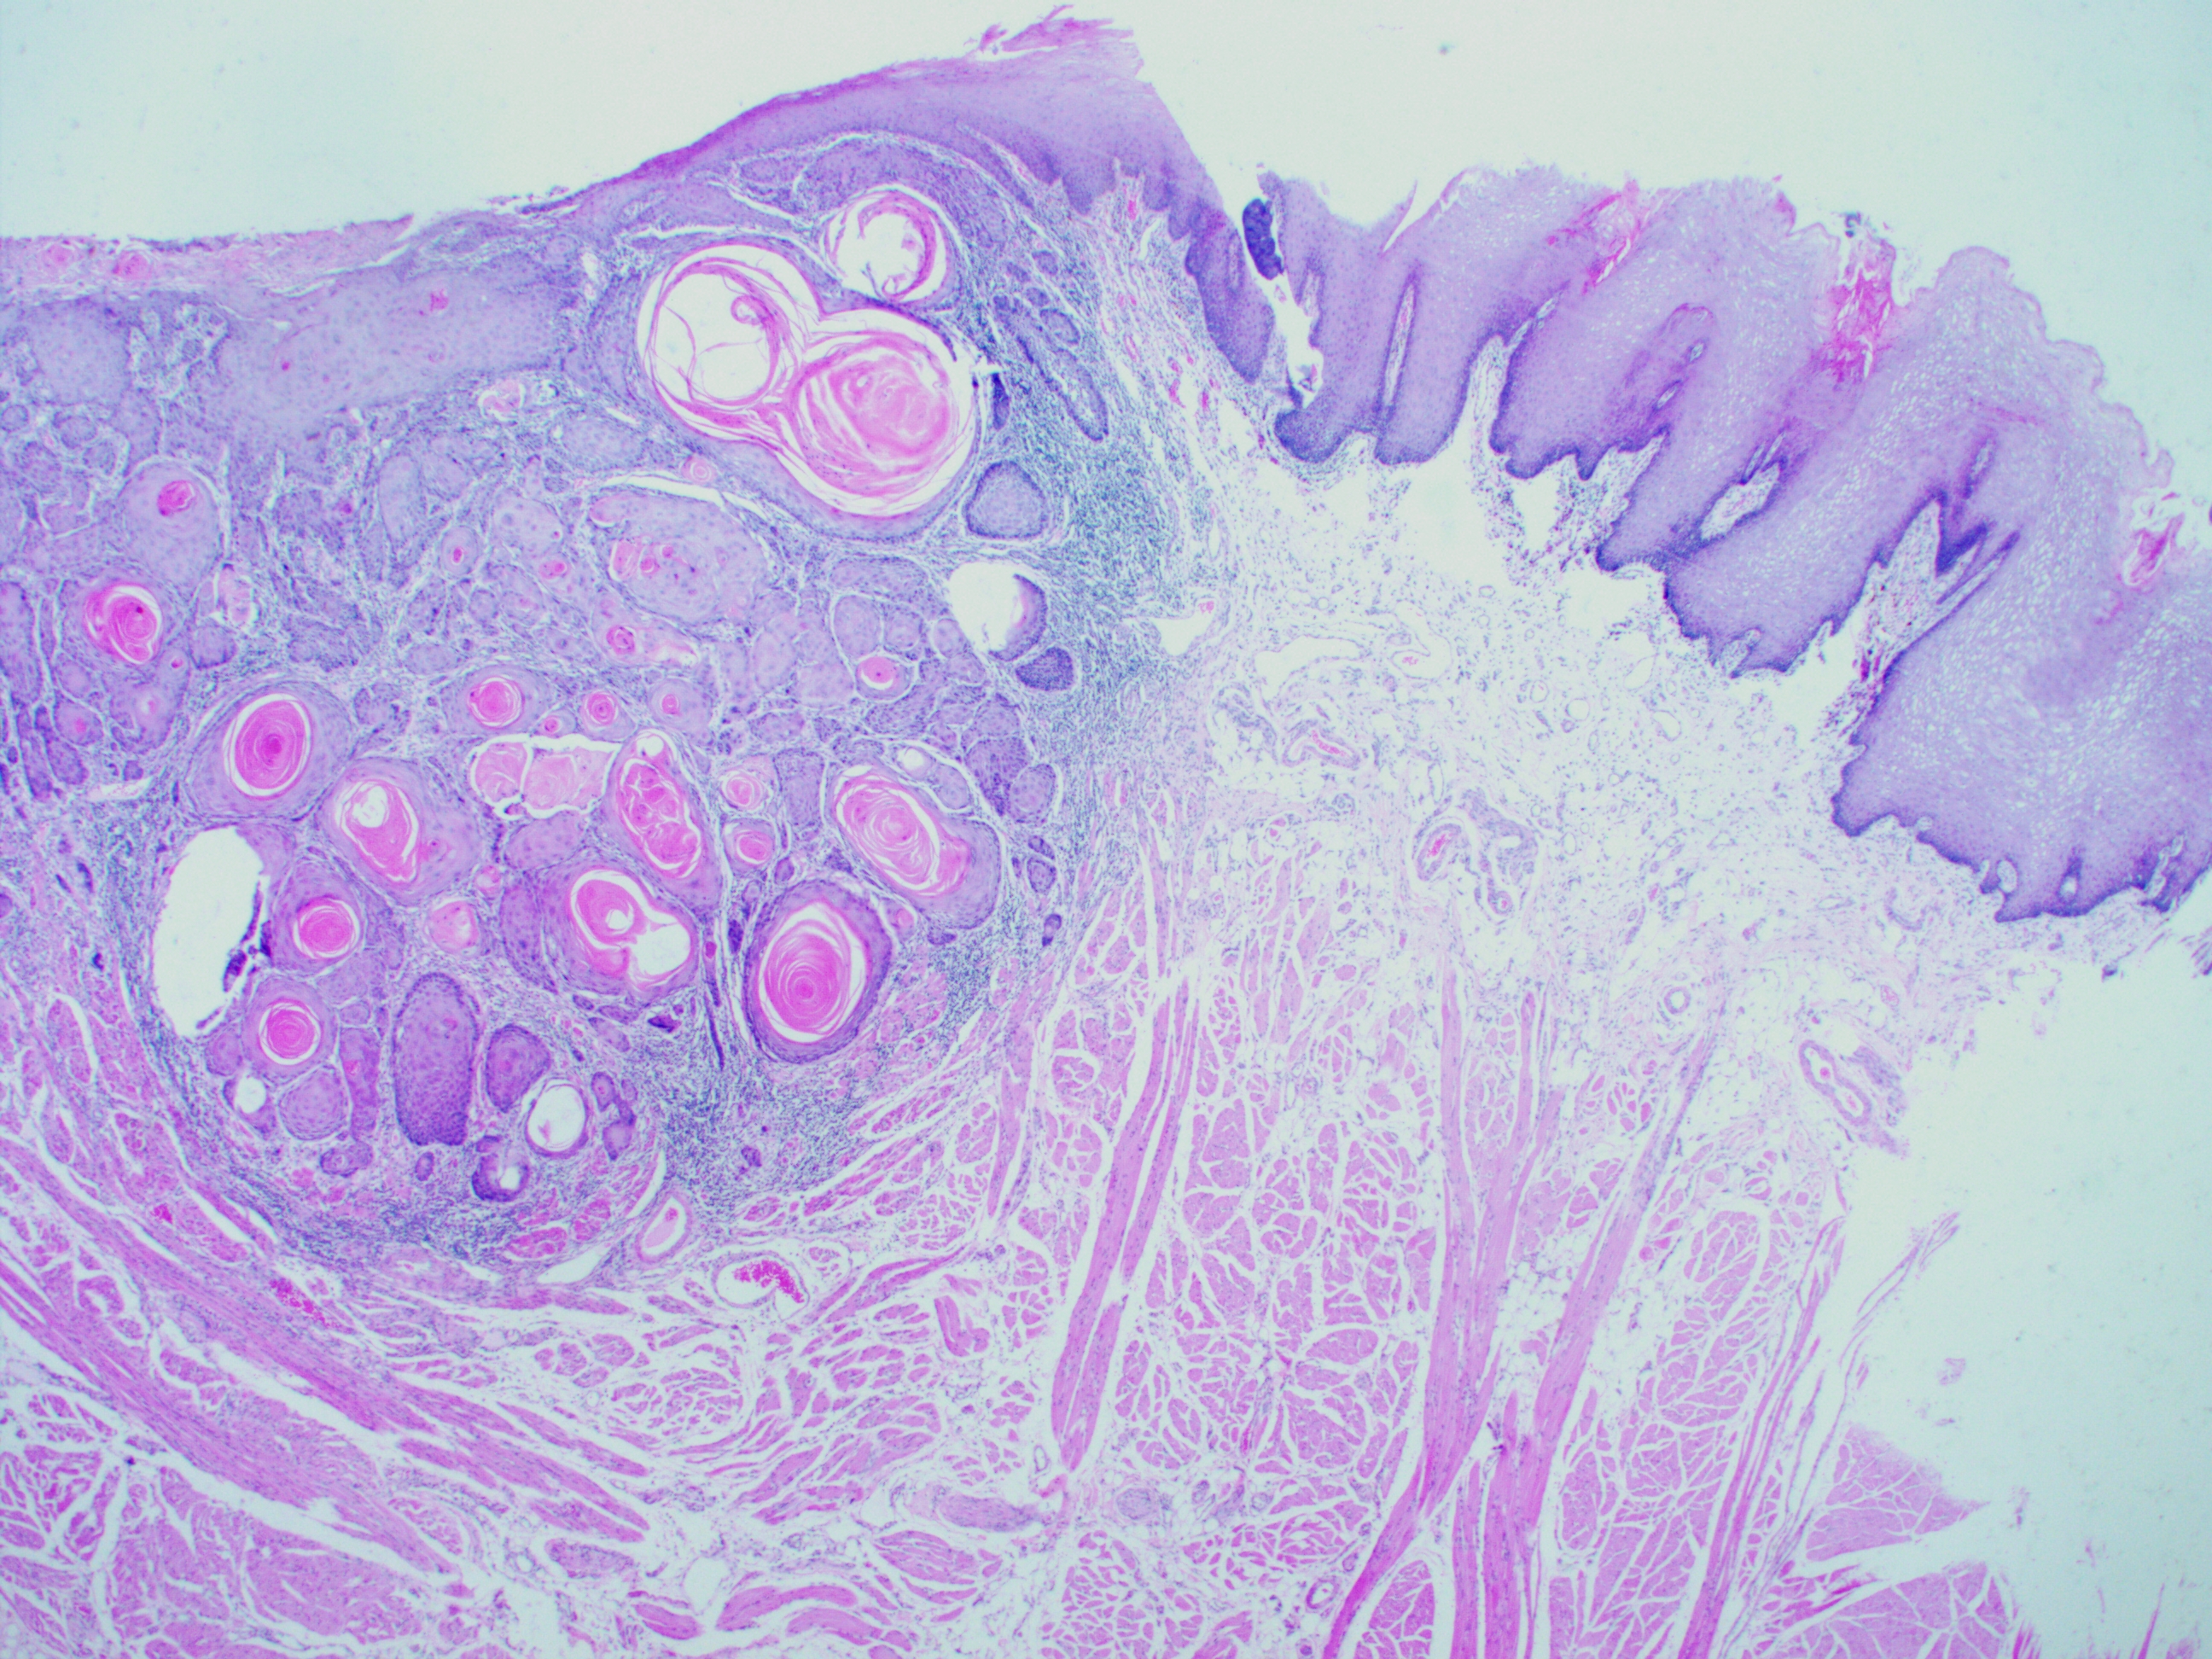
Image 1: H&E stain, 2x objective.
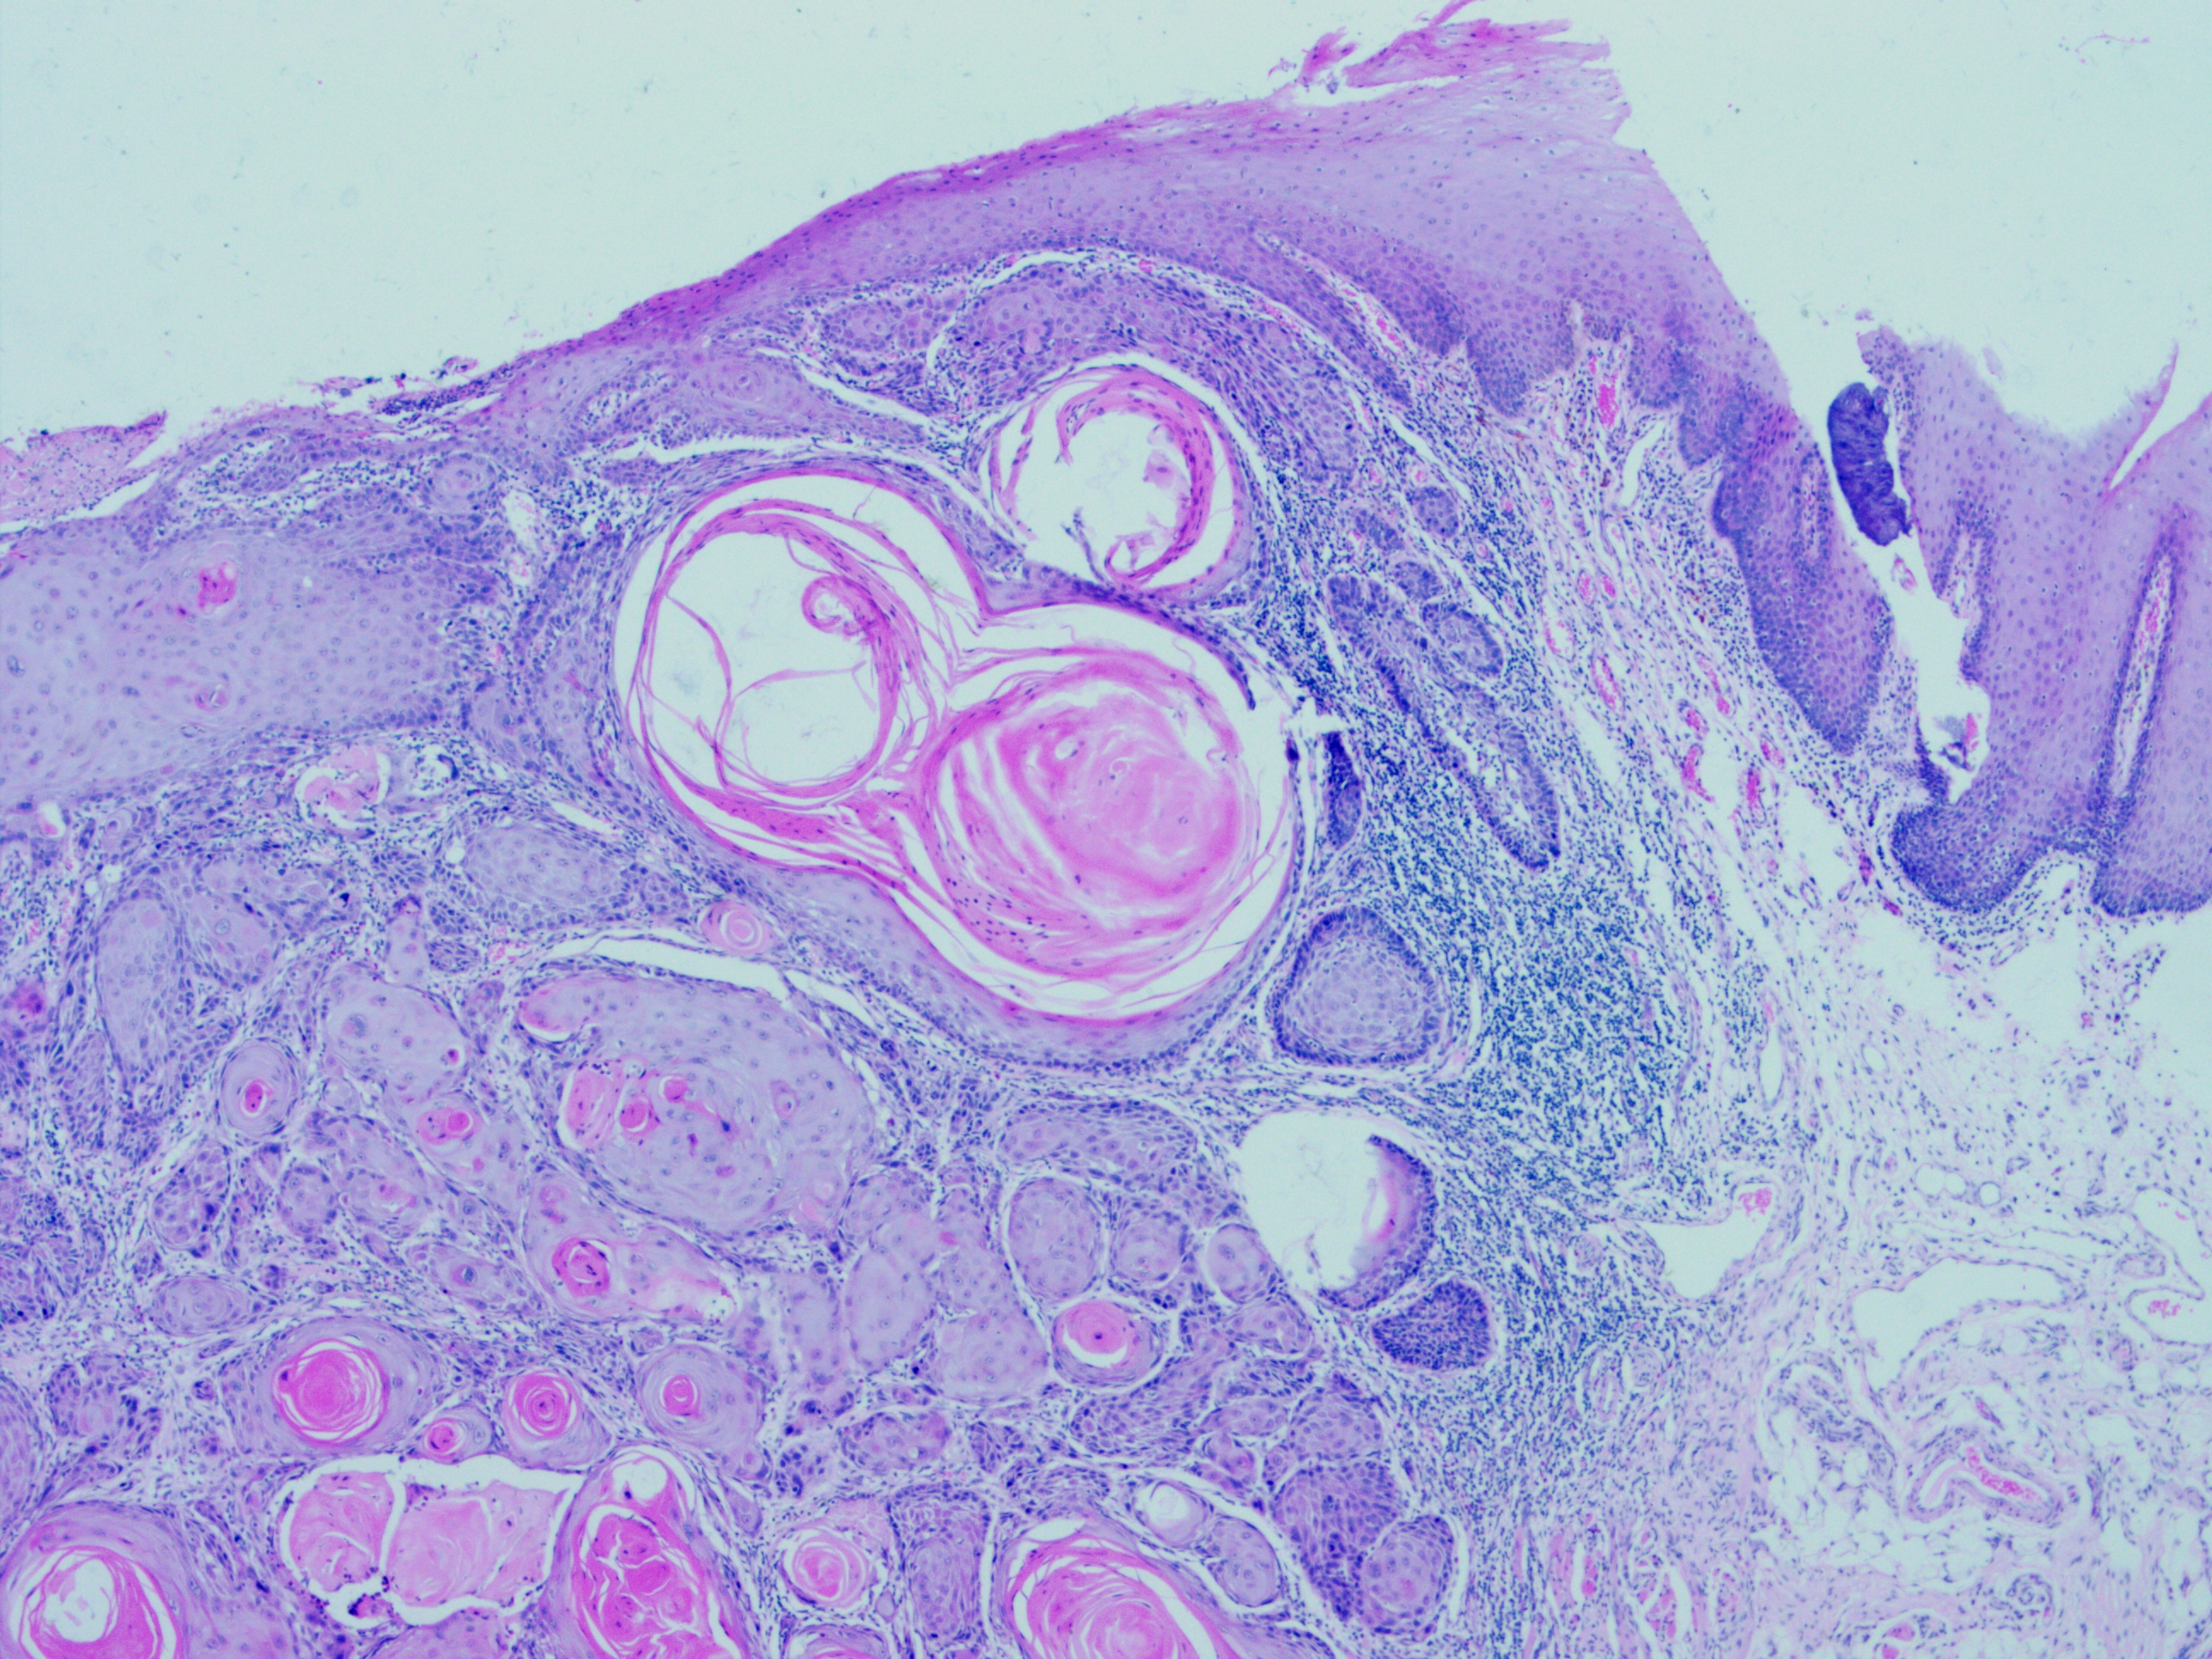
Image 2: H&E stain, 4x objective.
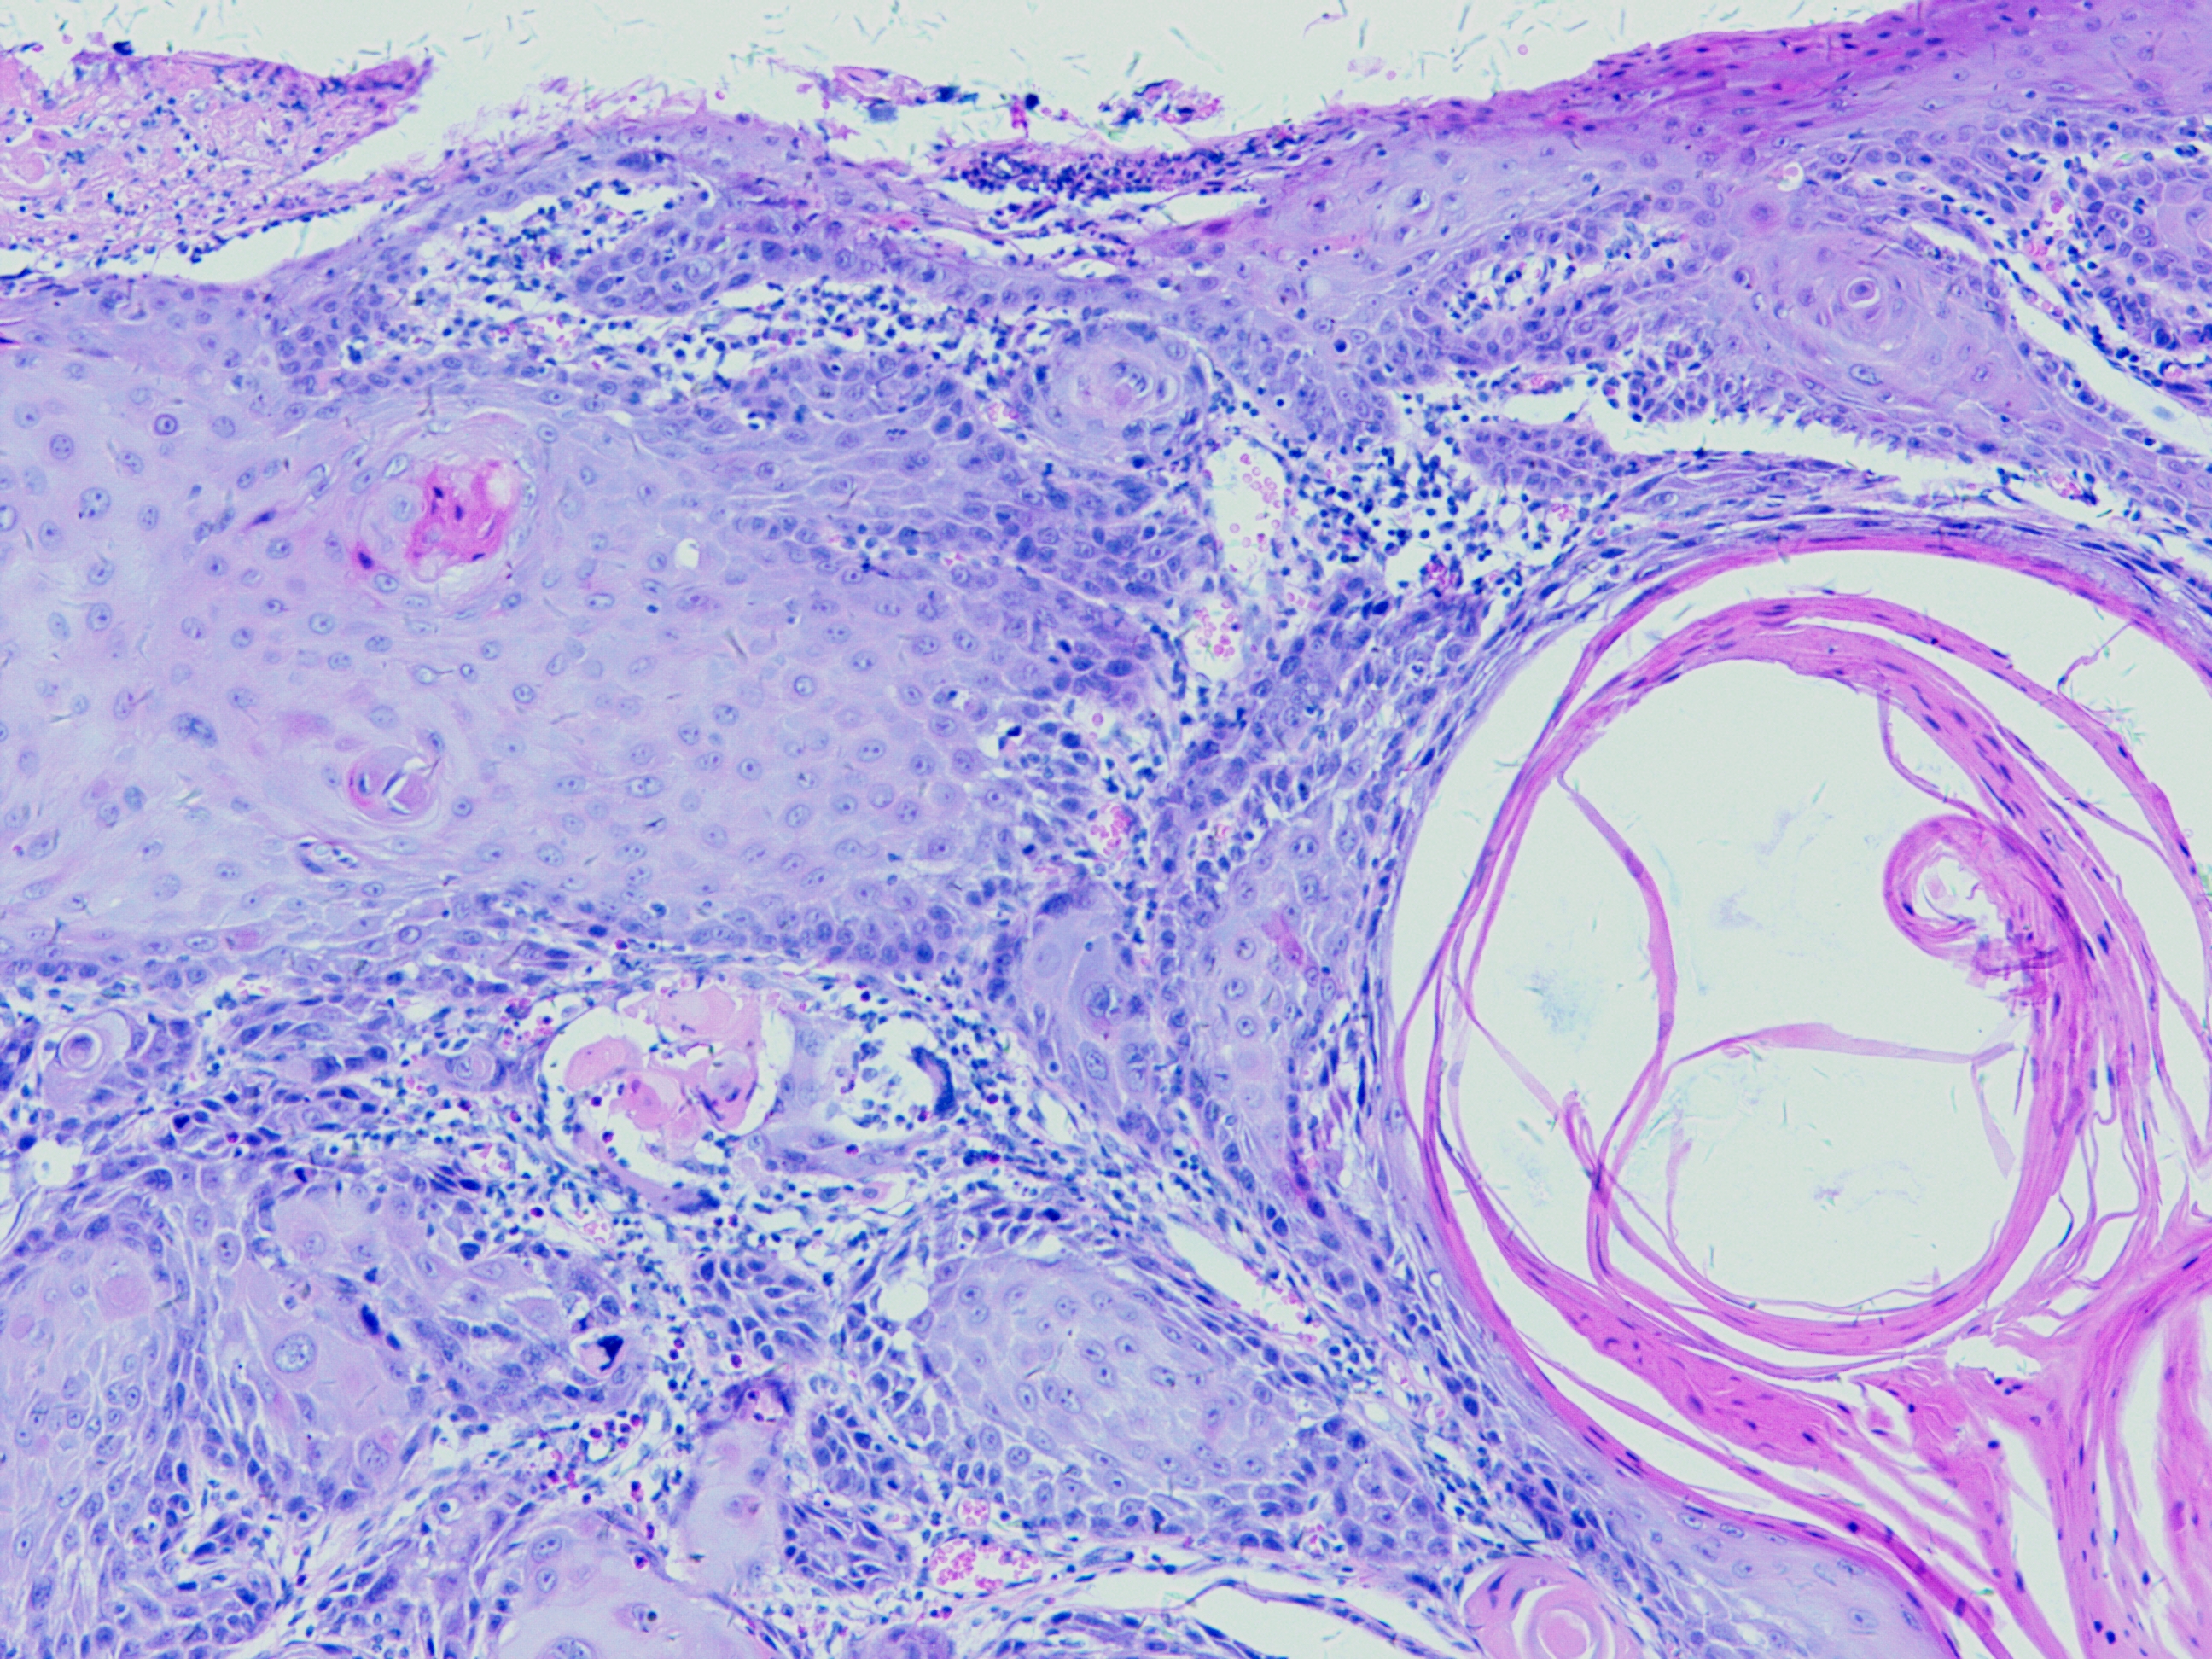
Image 3: H&E stain, 10x objective.
Light microscopy, hematoxylin and eosin stain, tissue from the tongue. In view is the tumor.
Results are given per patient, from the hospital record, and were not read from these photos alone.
Diagnosis: oral squamous cell carcinoma
Histologic grade: well differentiated
Vascular invasion: not recorded
Perineural invasion: not recorded
Regional lymph node metastasis: not recorded
Surgical margin: negative